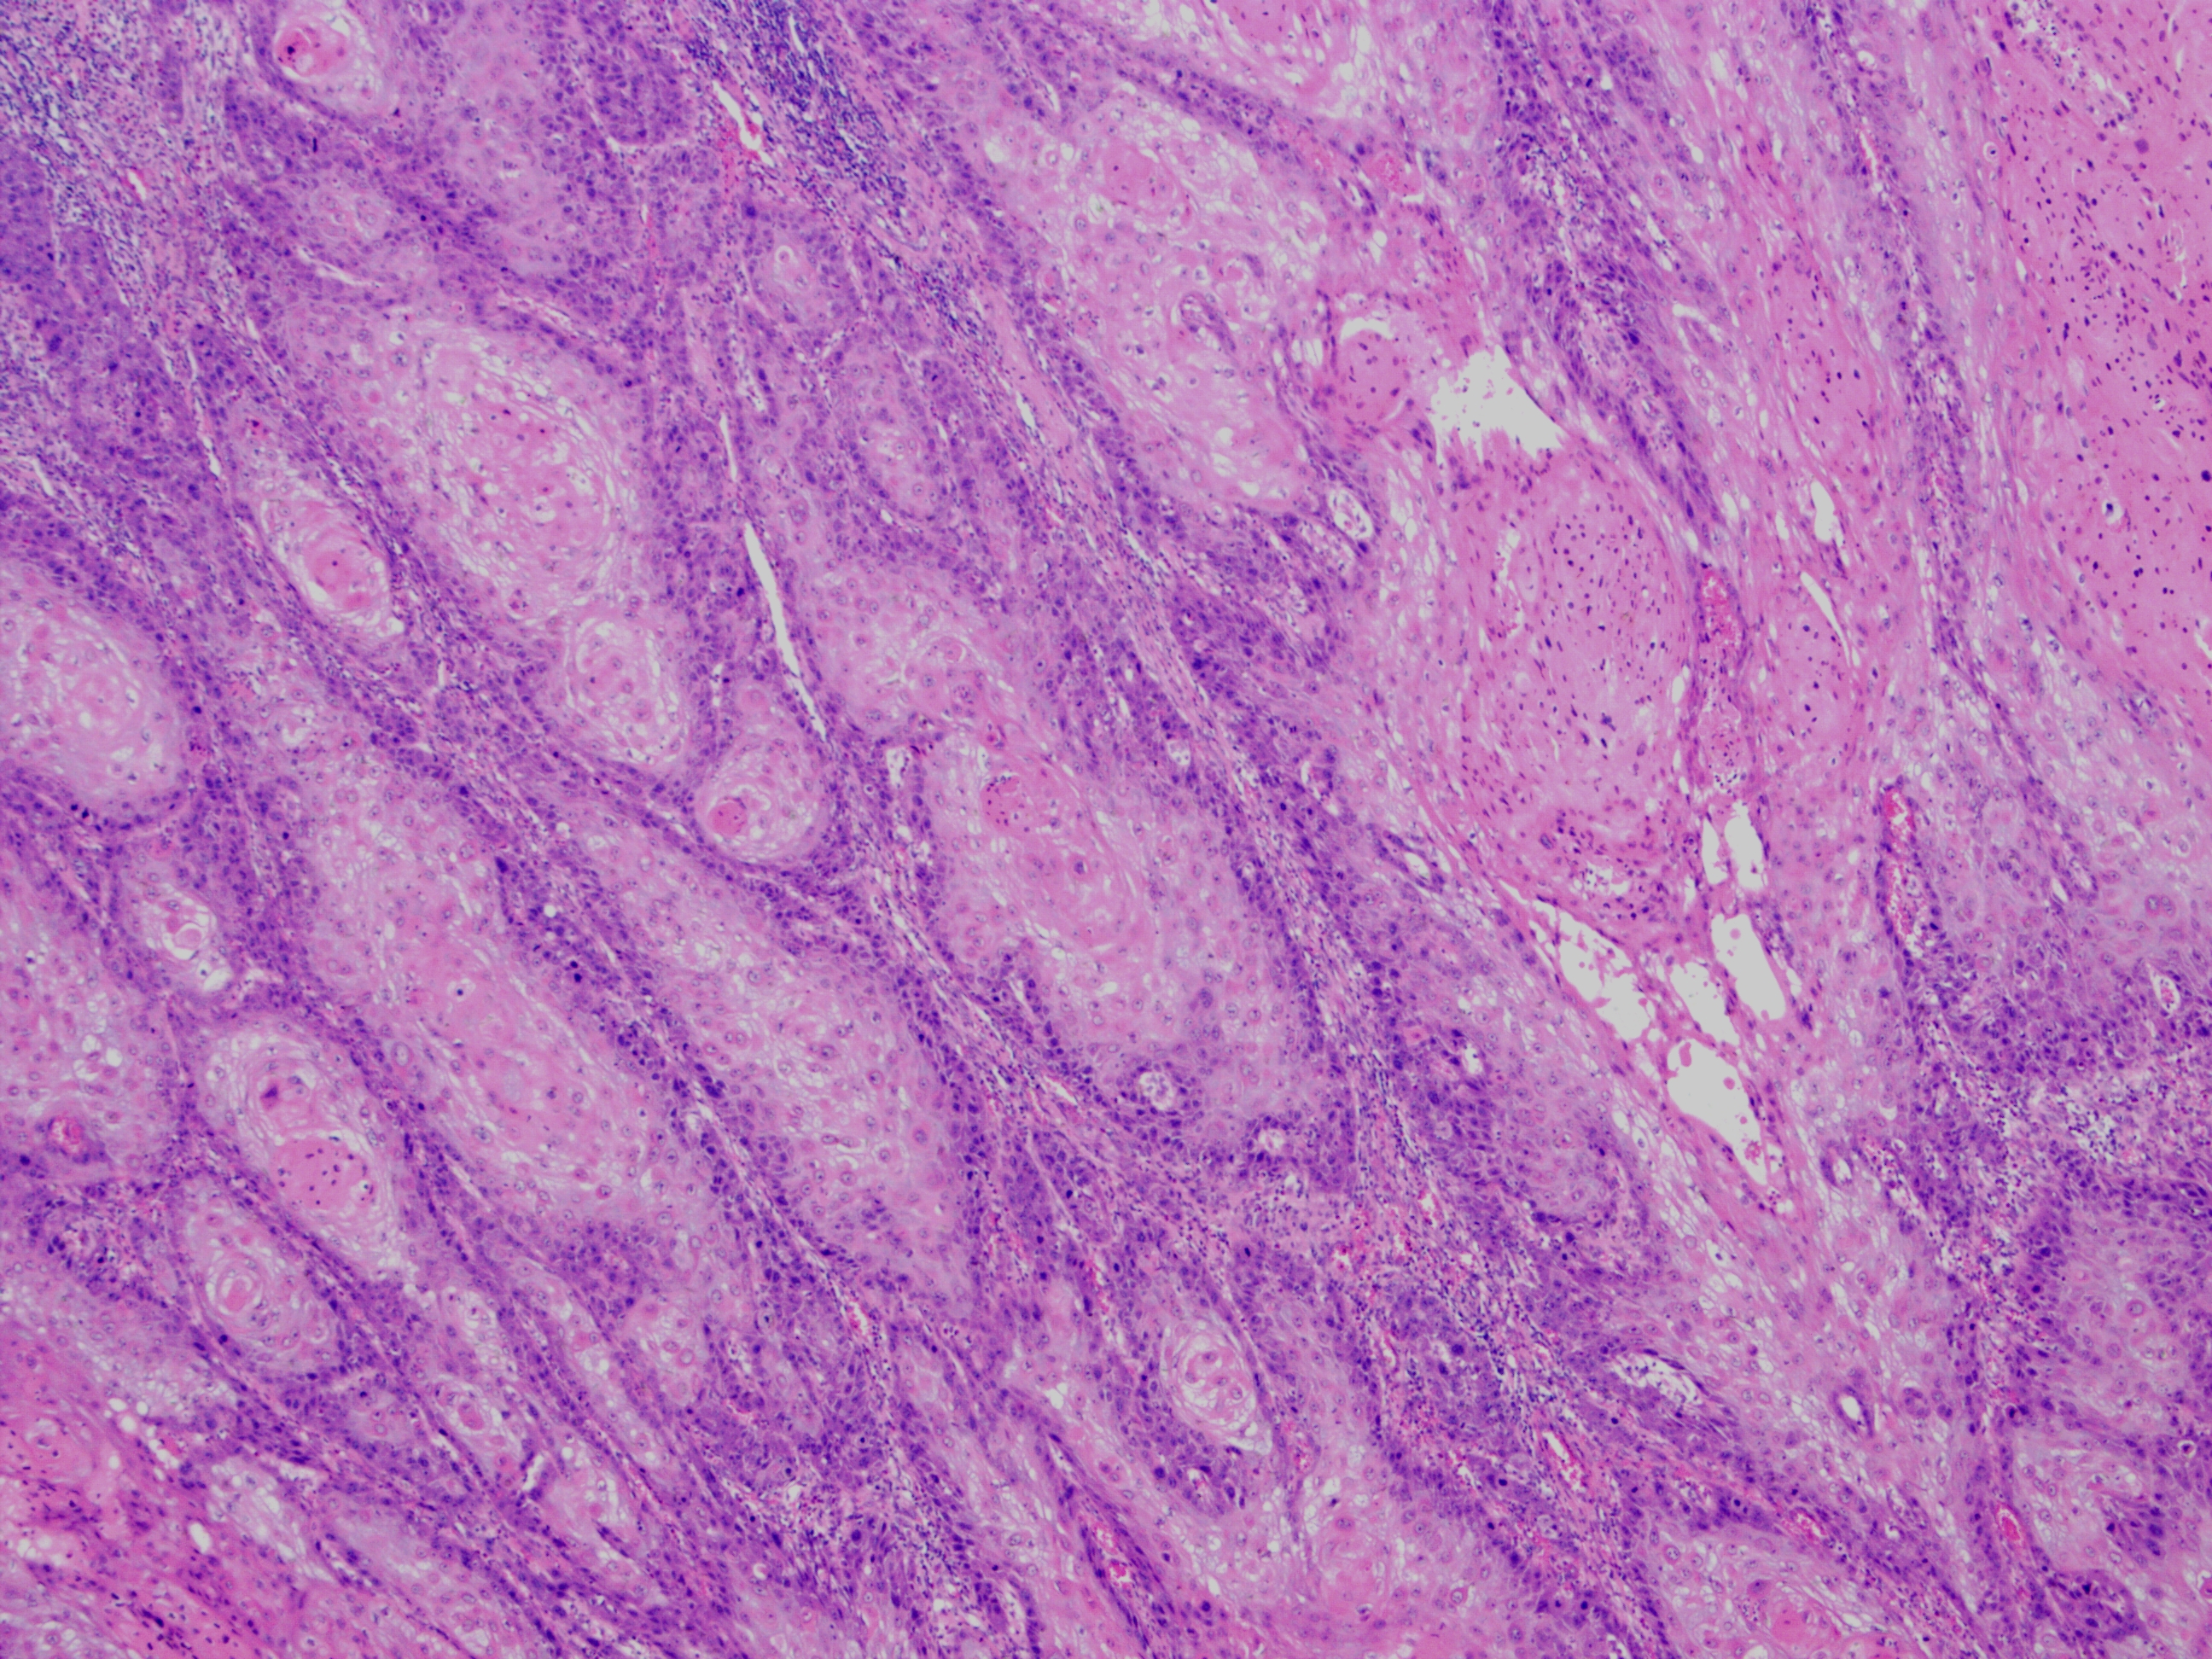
View 1: total magnification 40×.
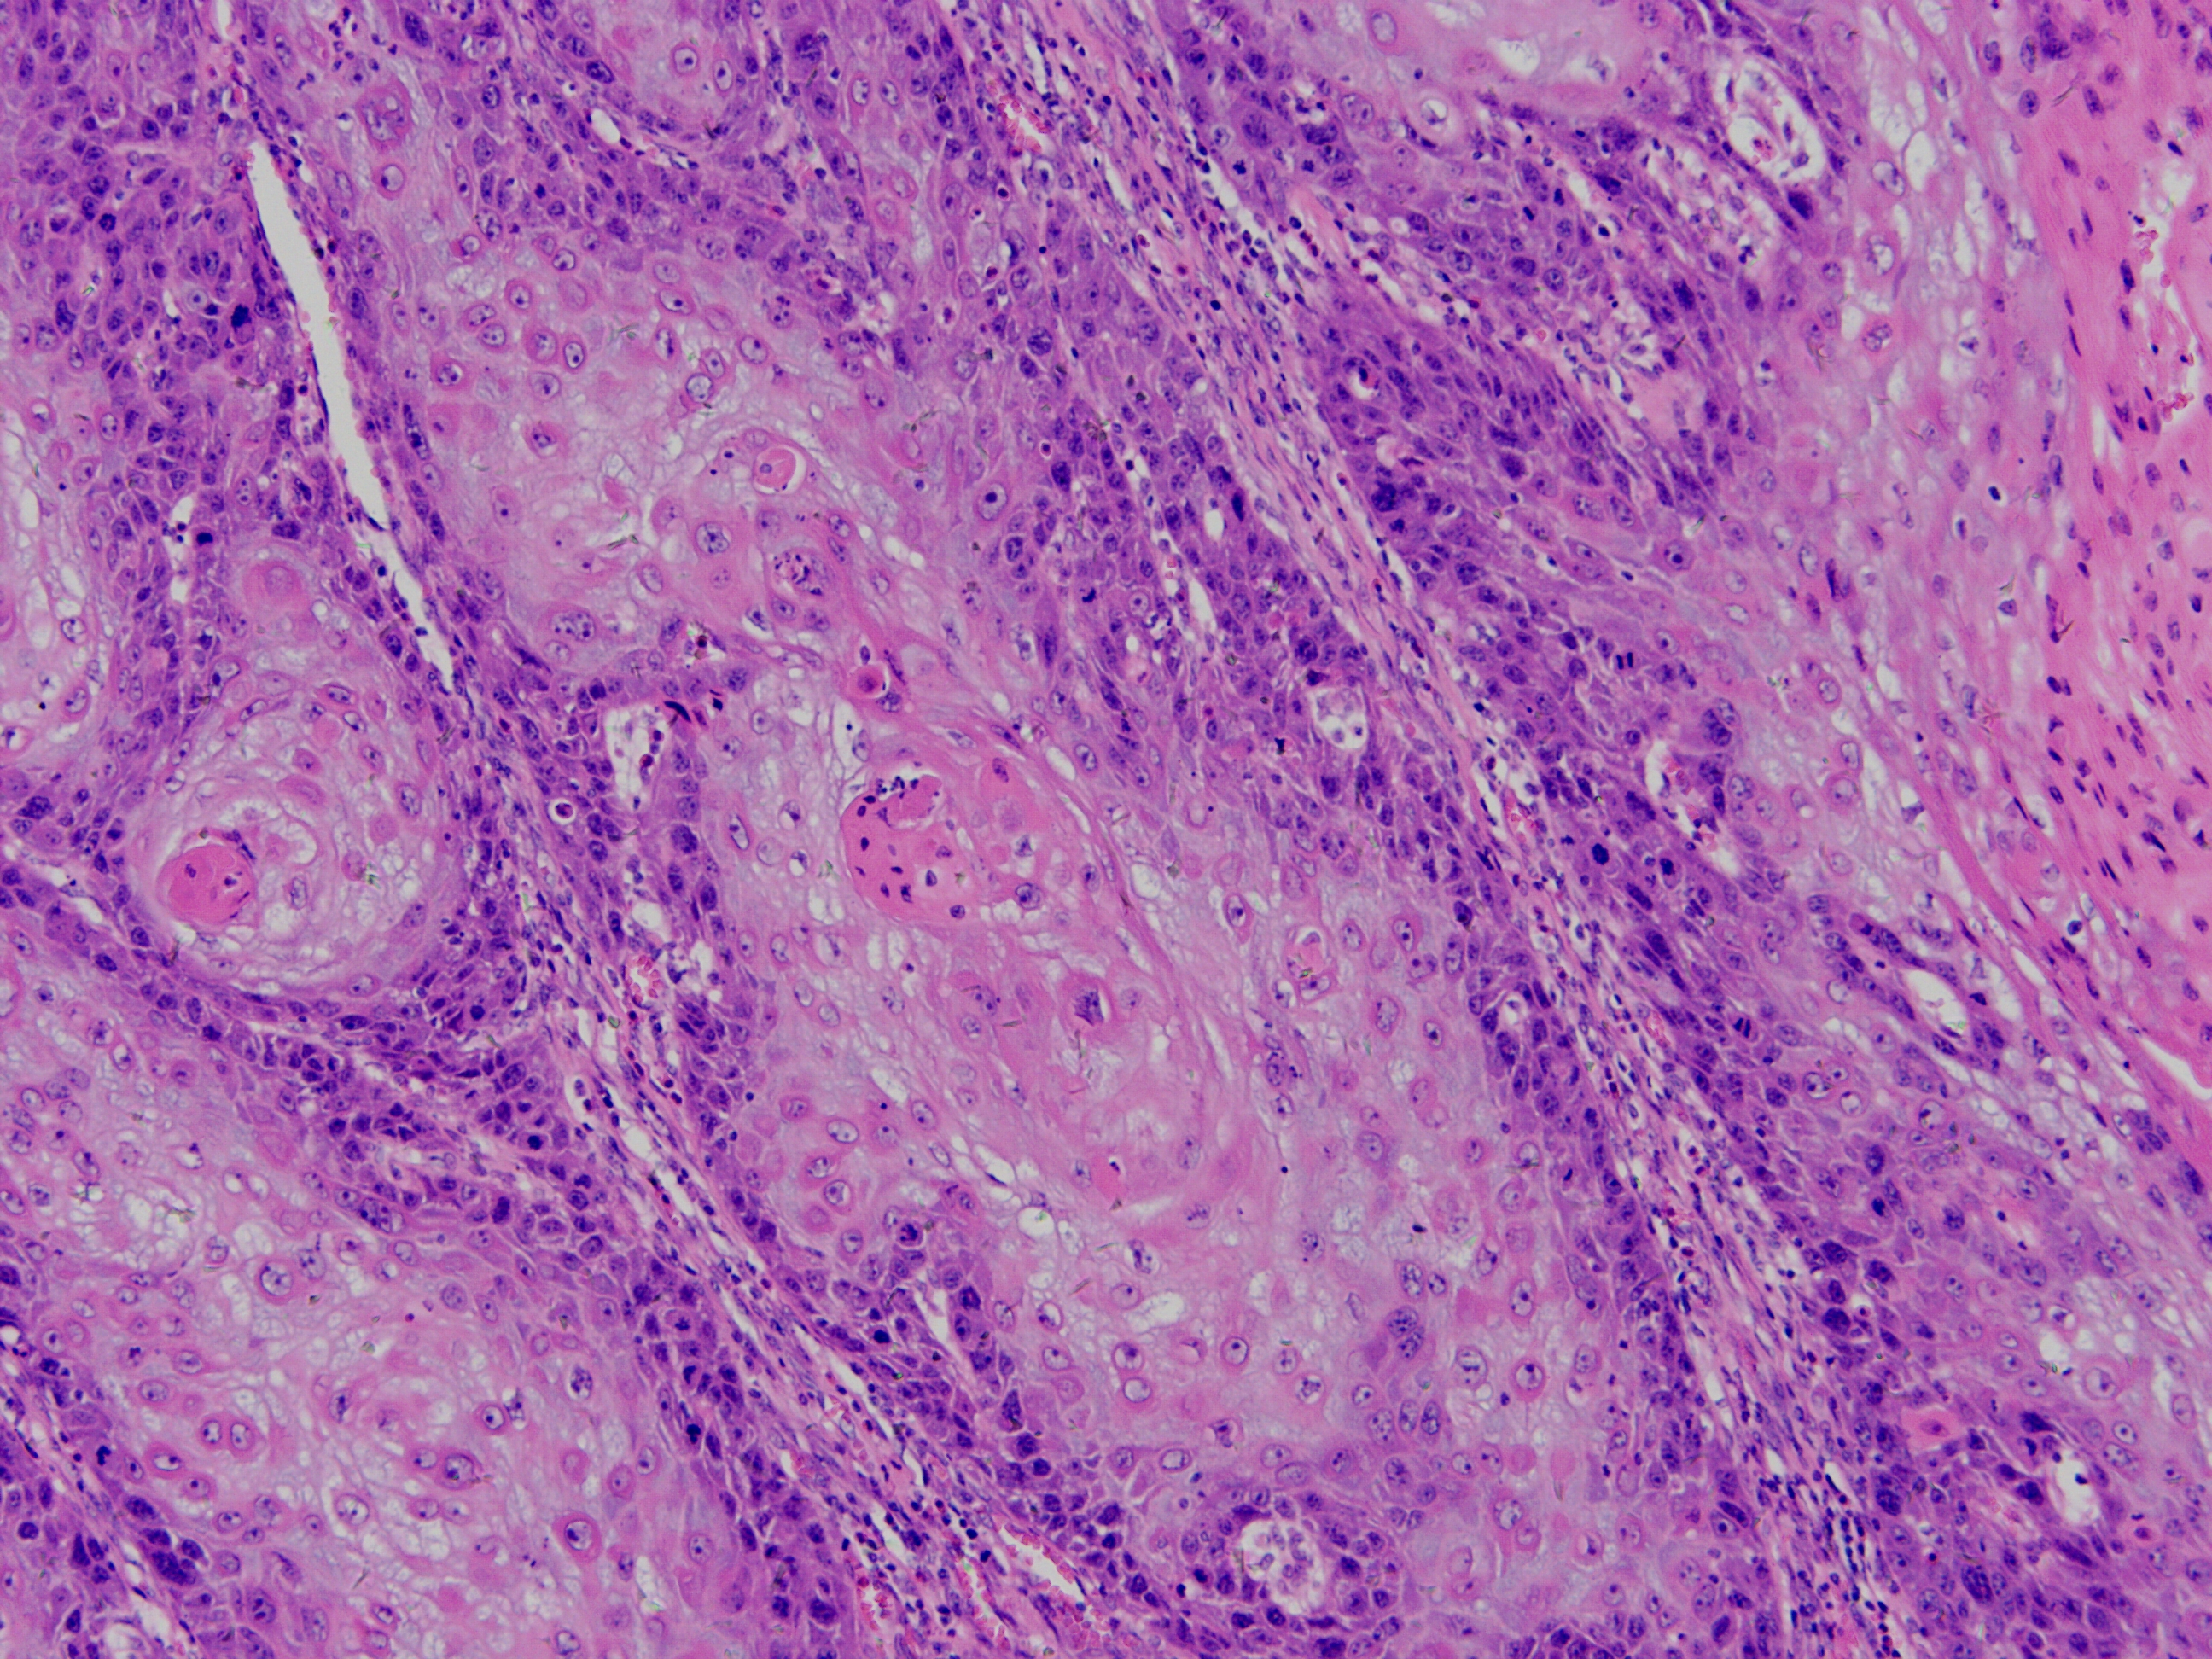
View 2: total magnification 100×.
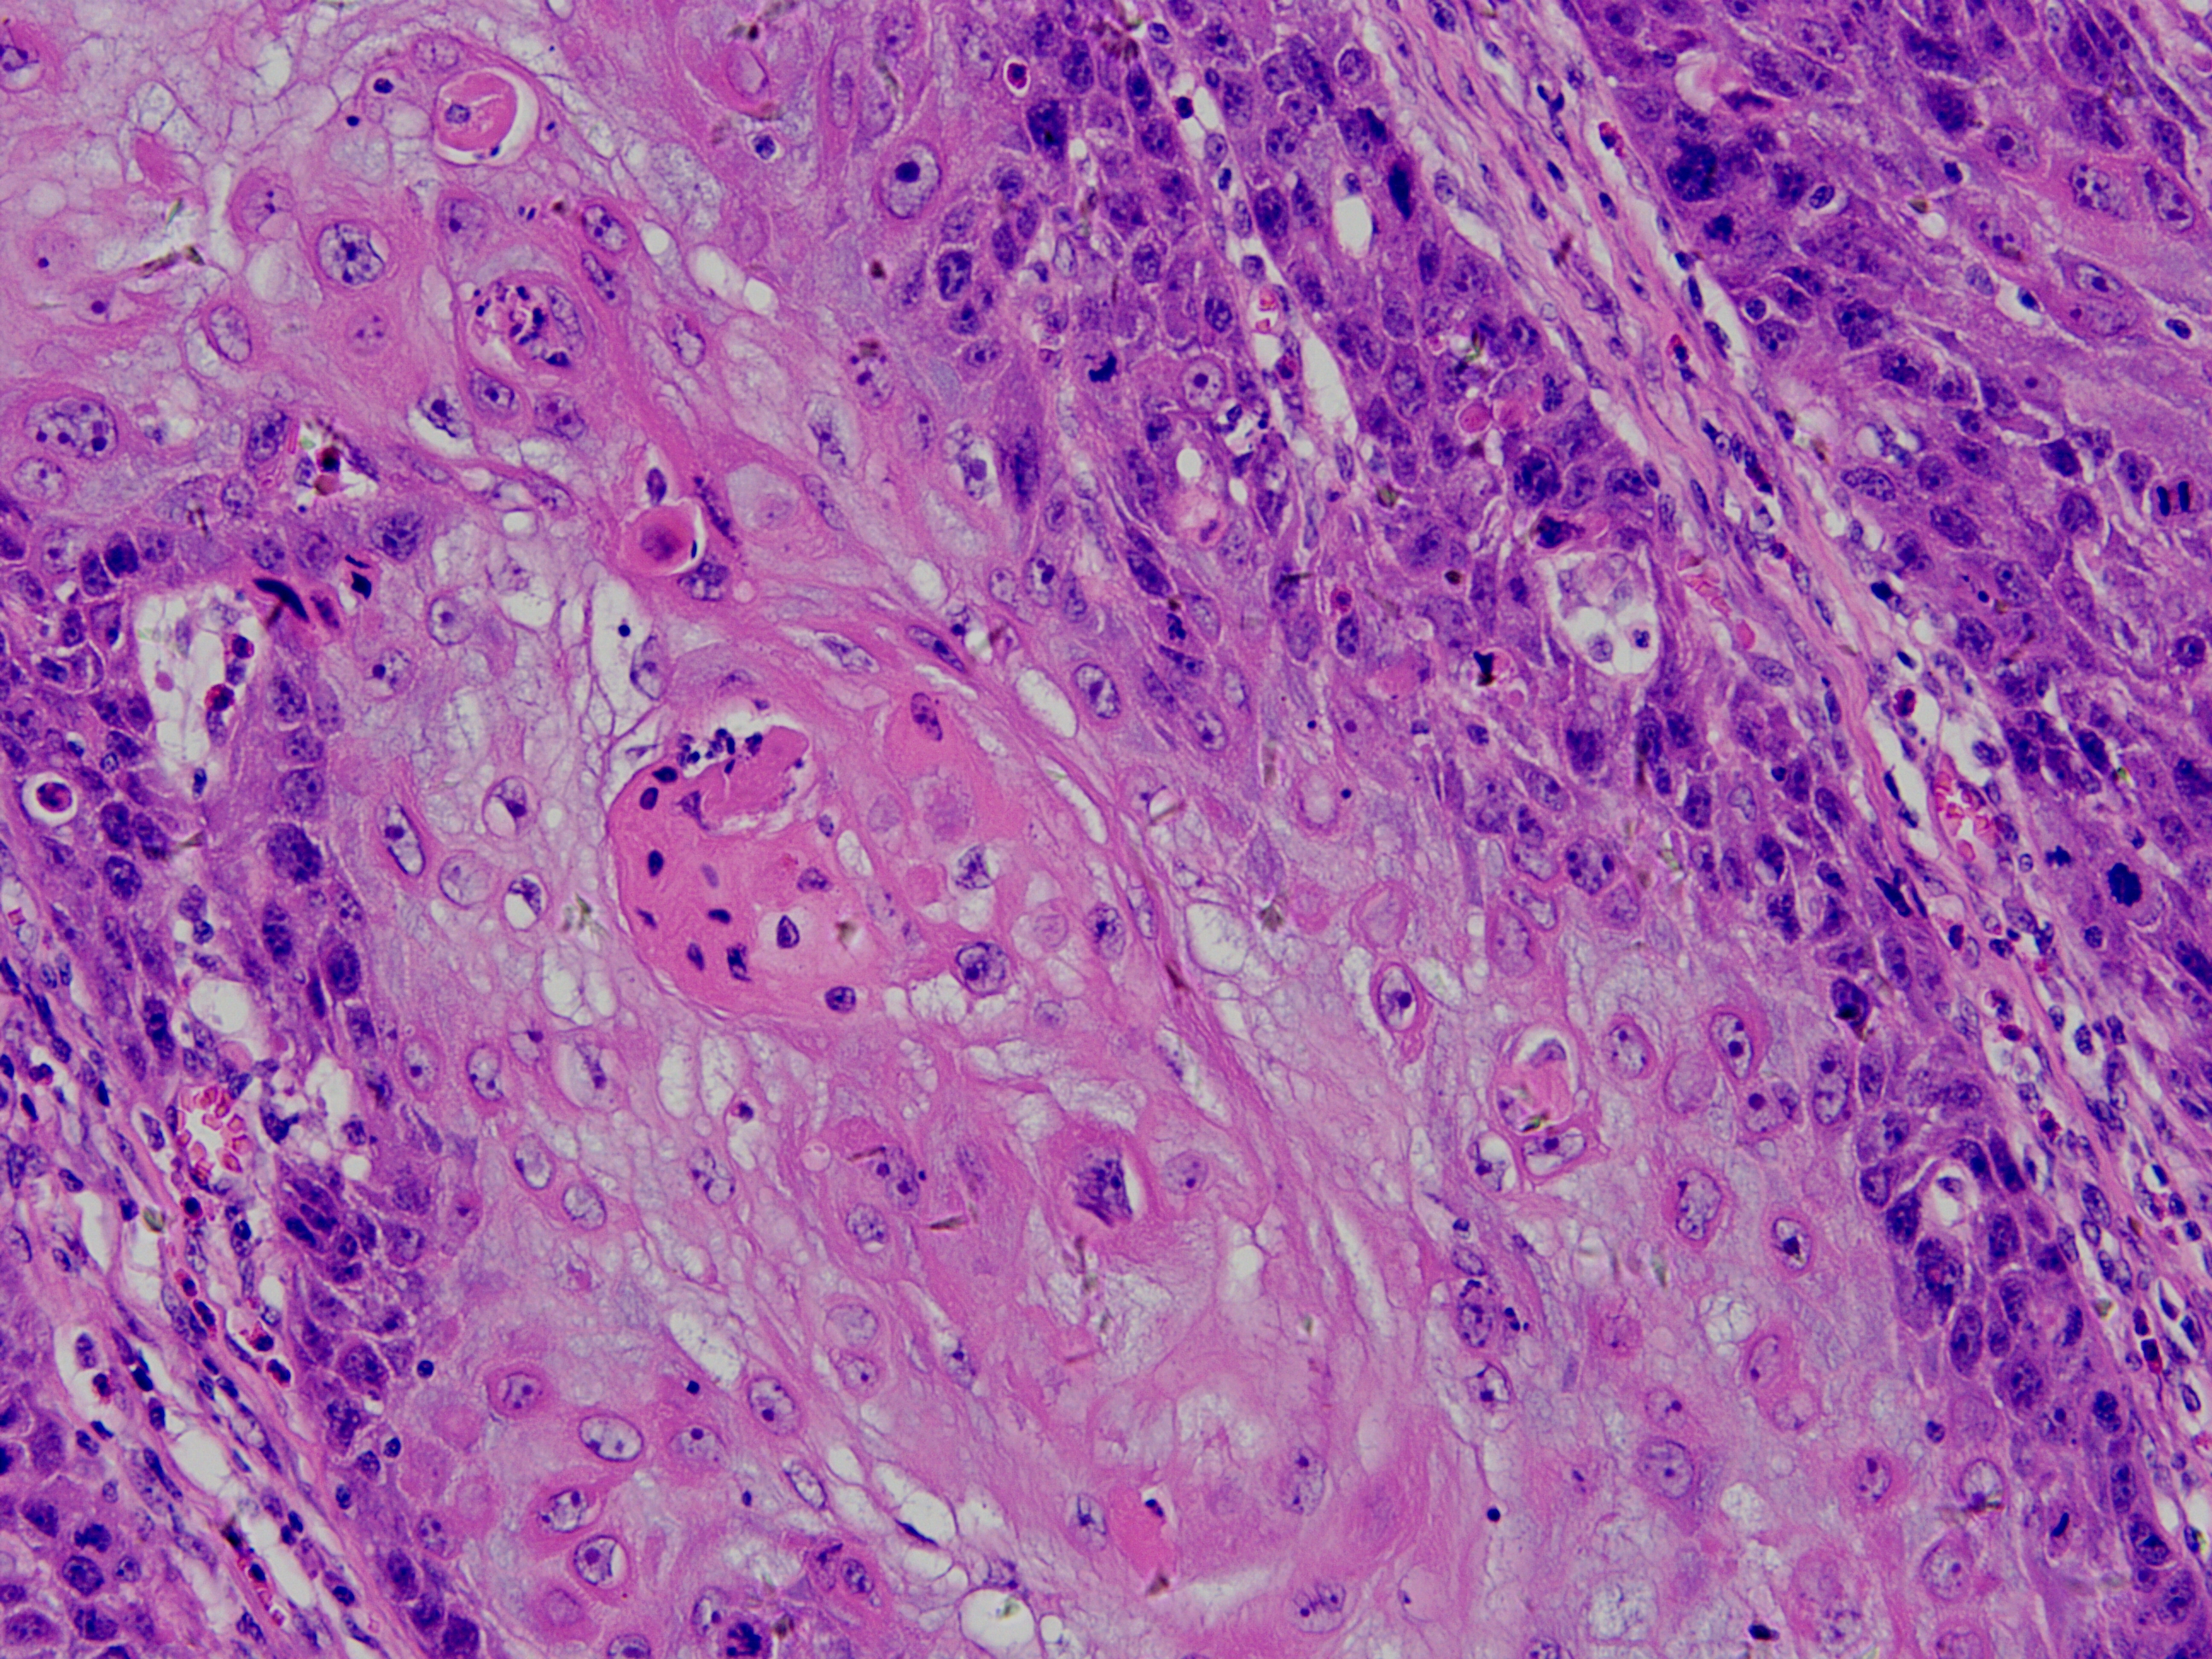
View 3: total magnification 200×.
Histology of a lesion of the gingiva or jaw (H&E). The pathologist photographed the tumor core.
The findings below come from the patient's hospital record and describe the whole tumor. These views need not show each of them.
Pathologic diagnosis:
Moderately differentiated oral squamous cell carcinoma.
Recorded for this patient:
There is no record of vascular invasion or perineural invasion (PNI). The resection margin was clear of tumor.